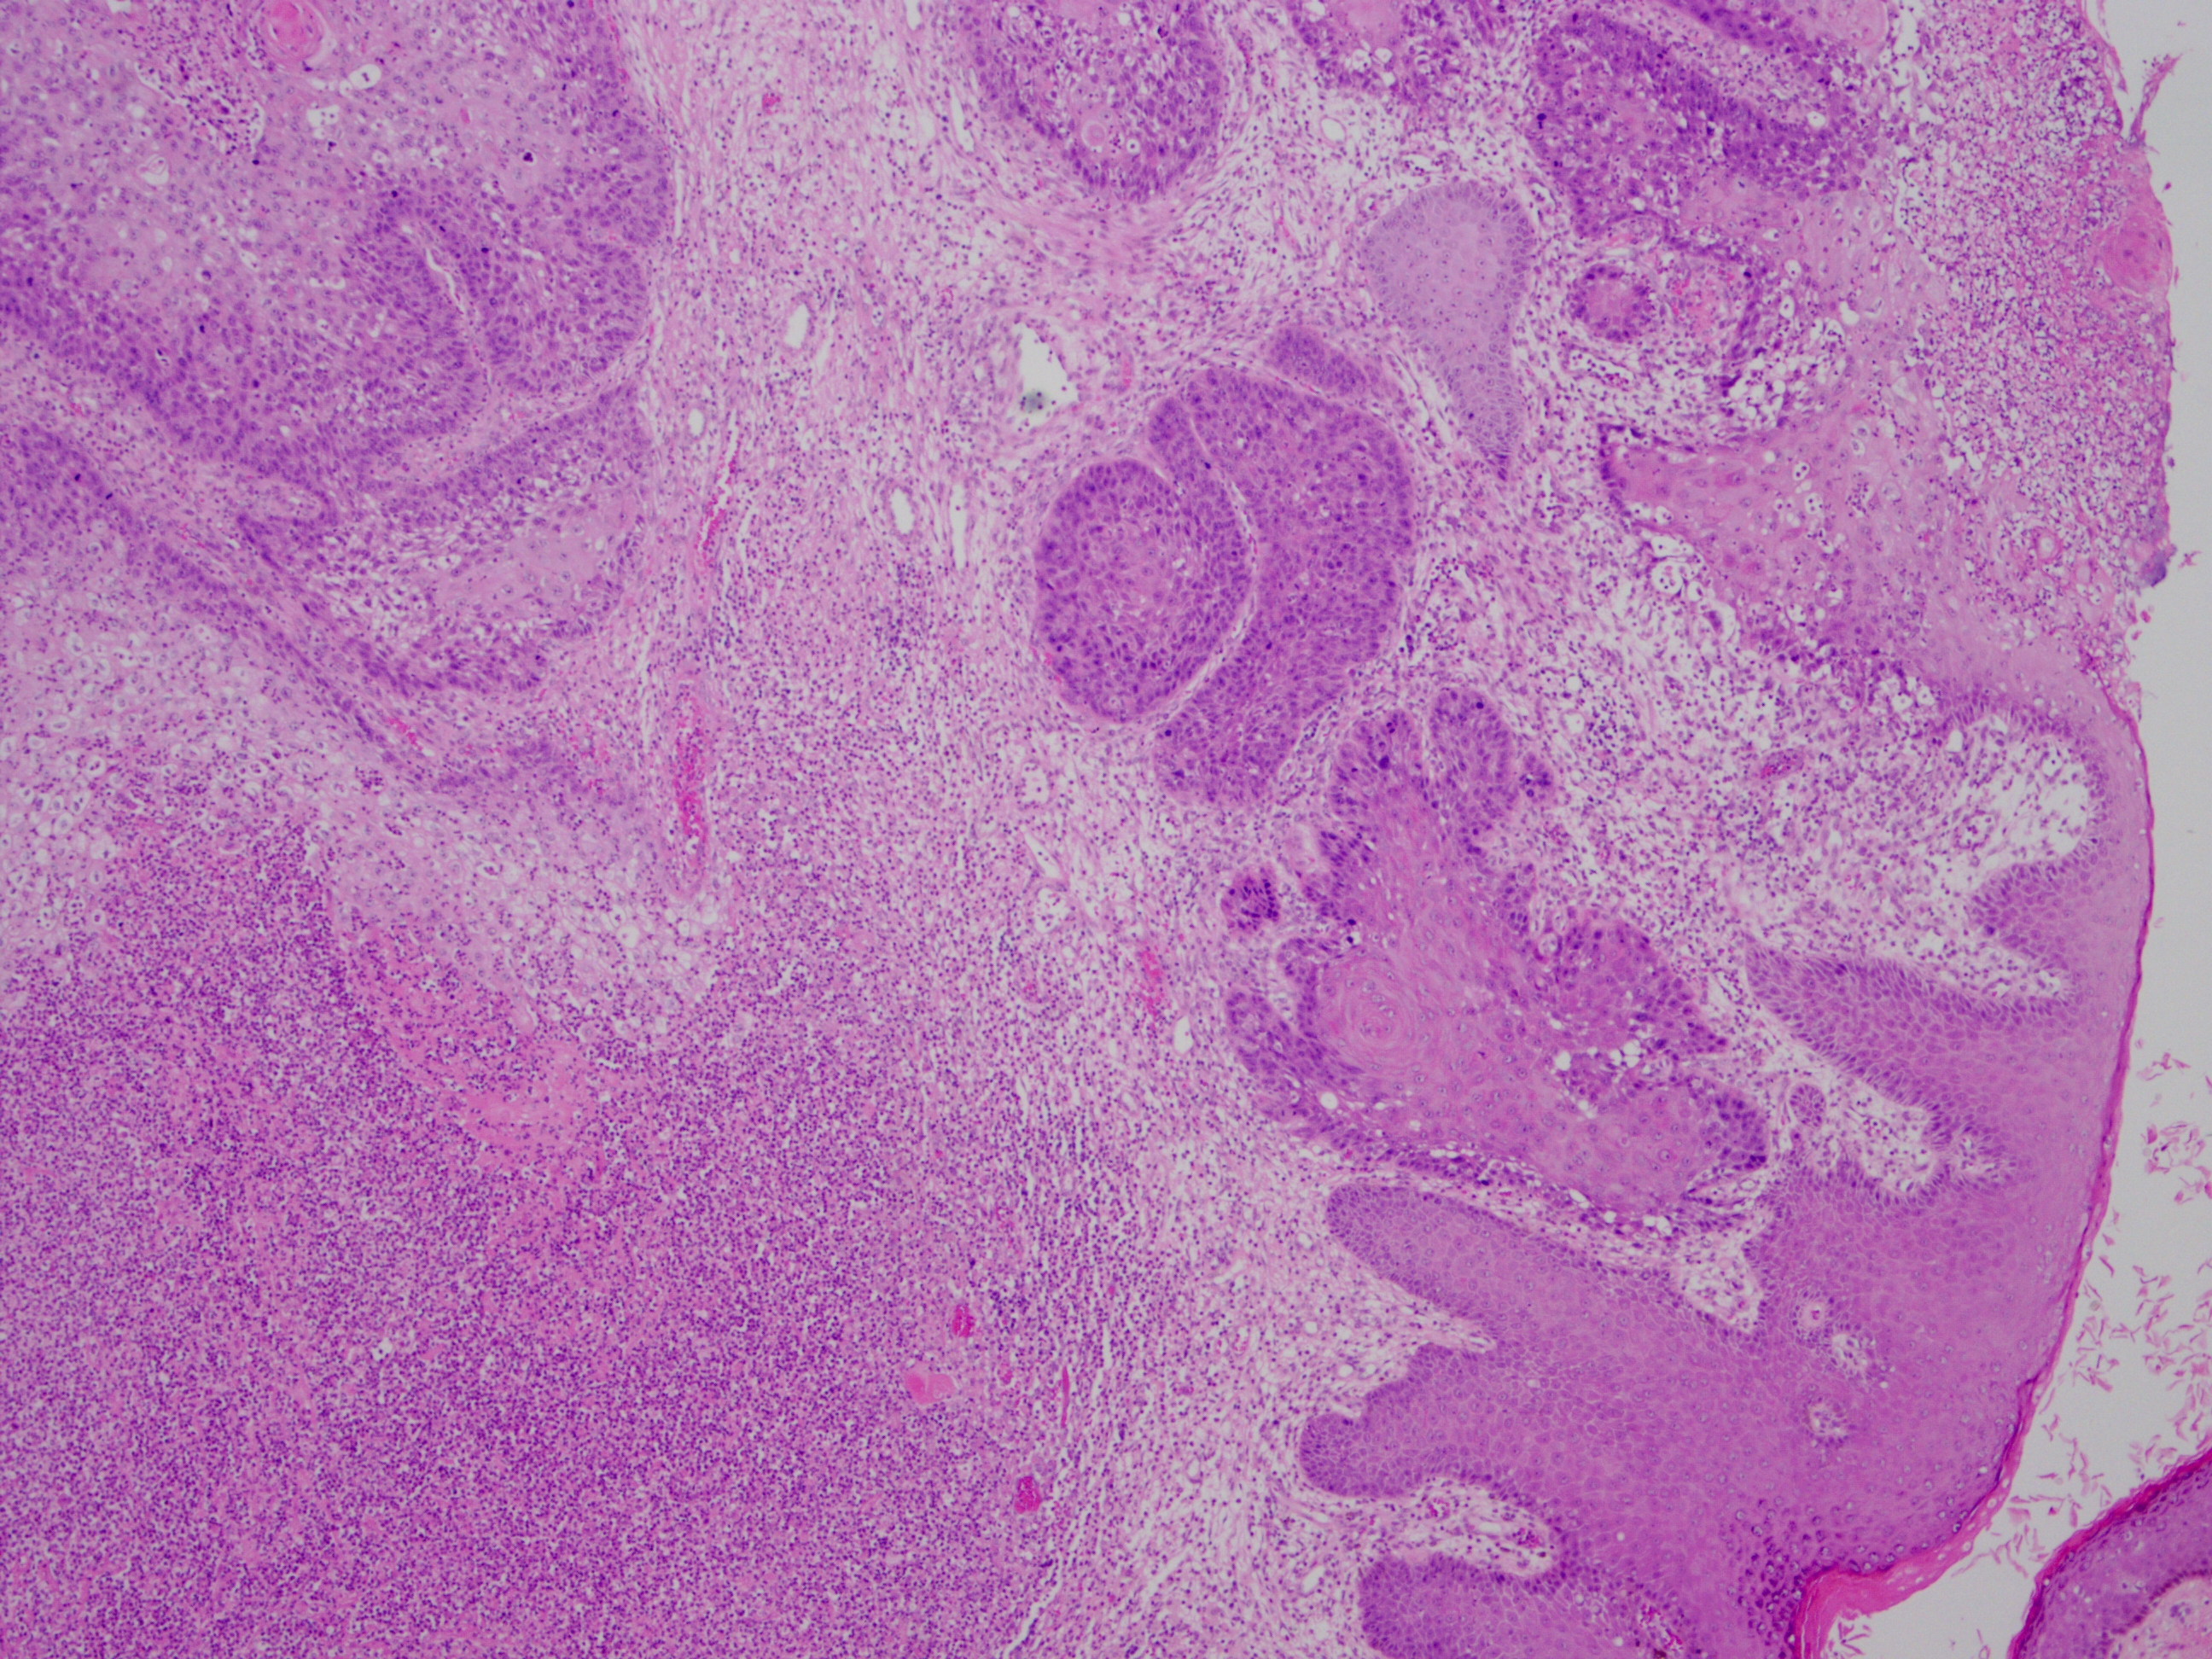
(H&E, original magnification x40)
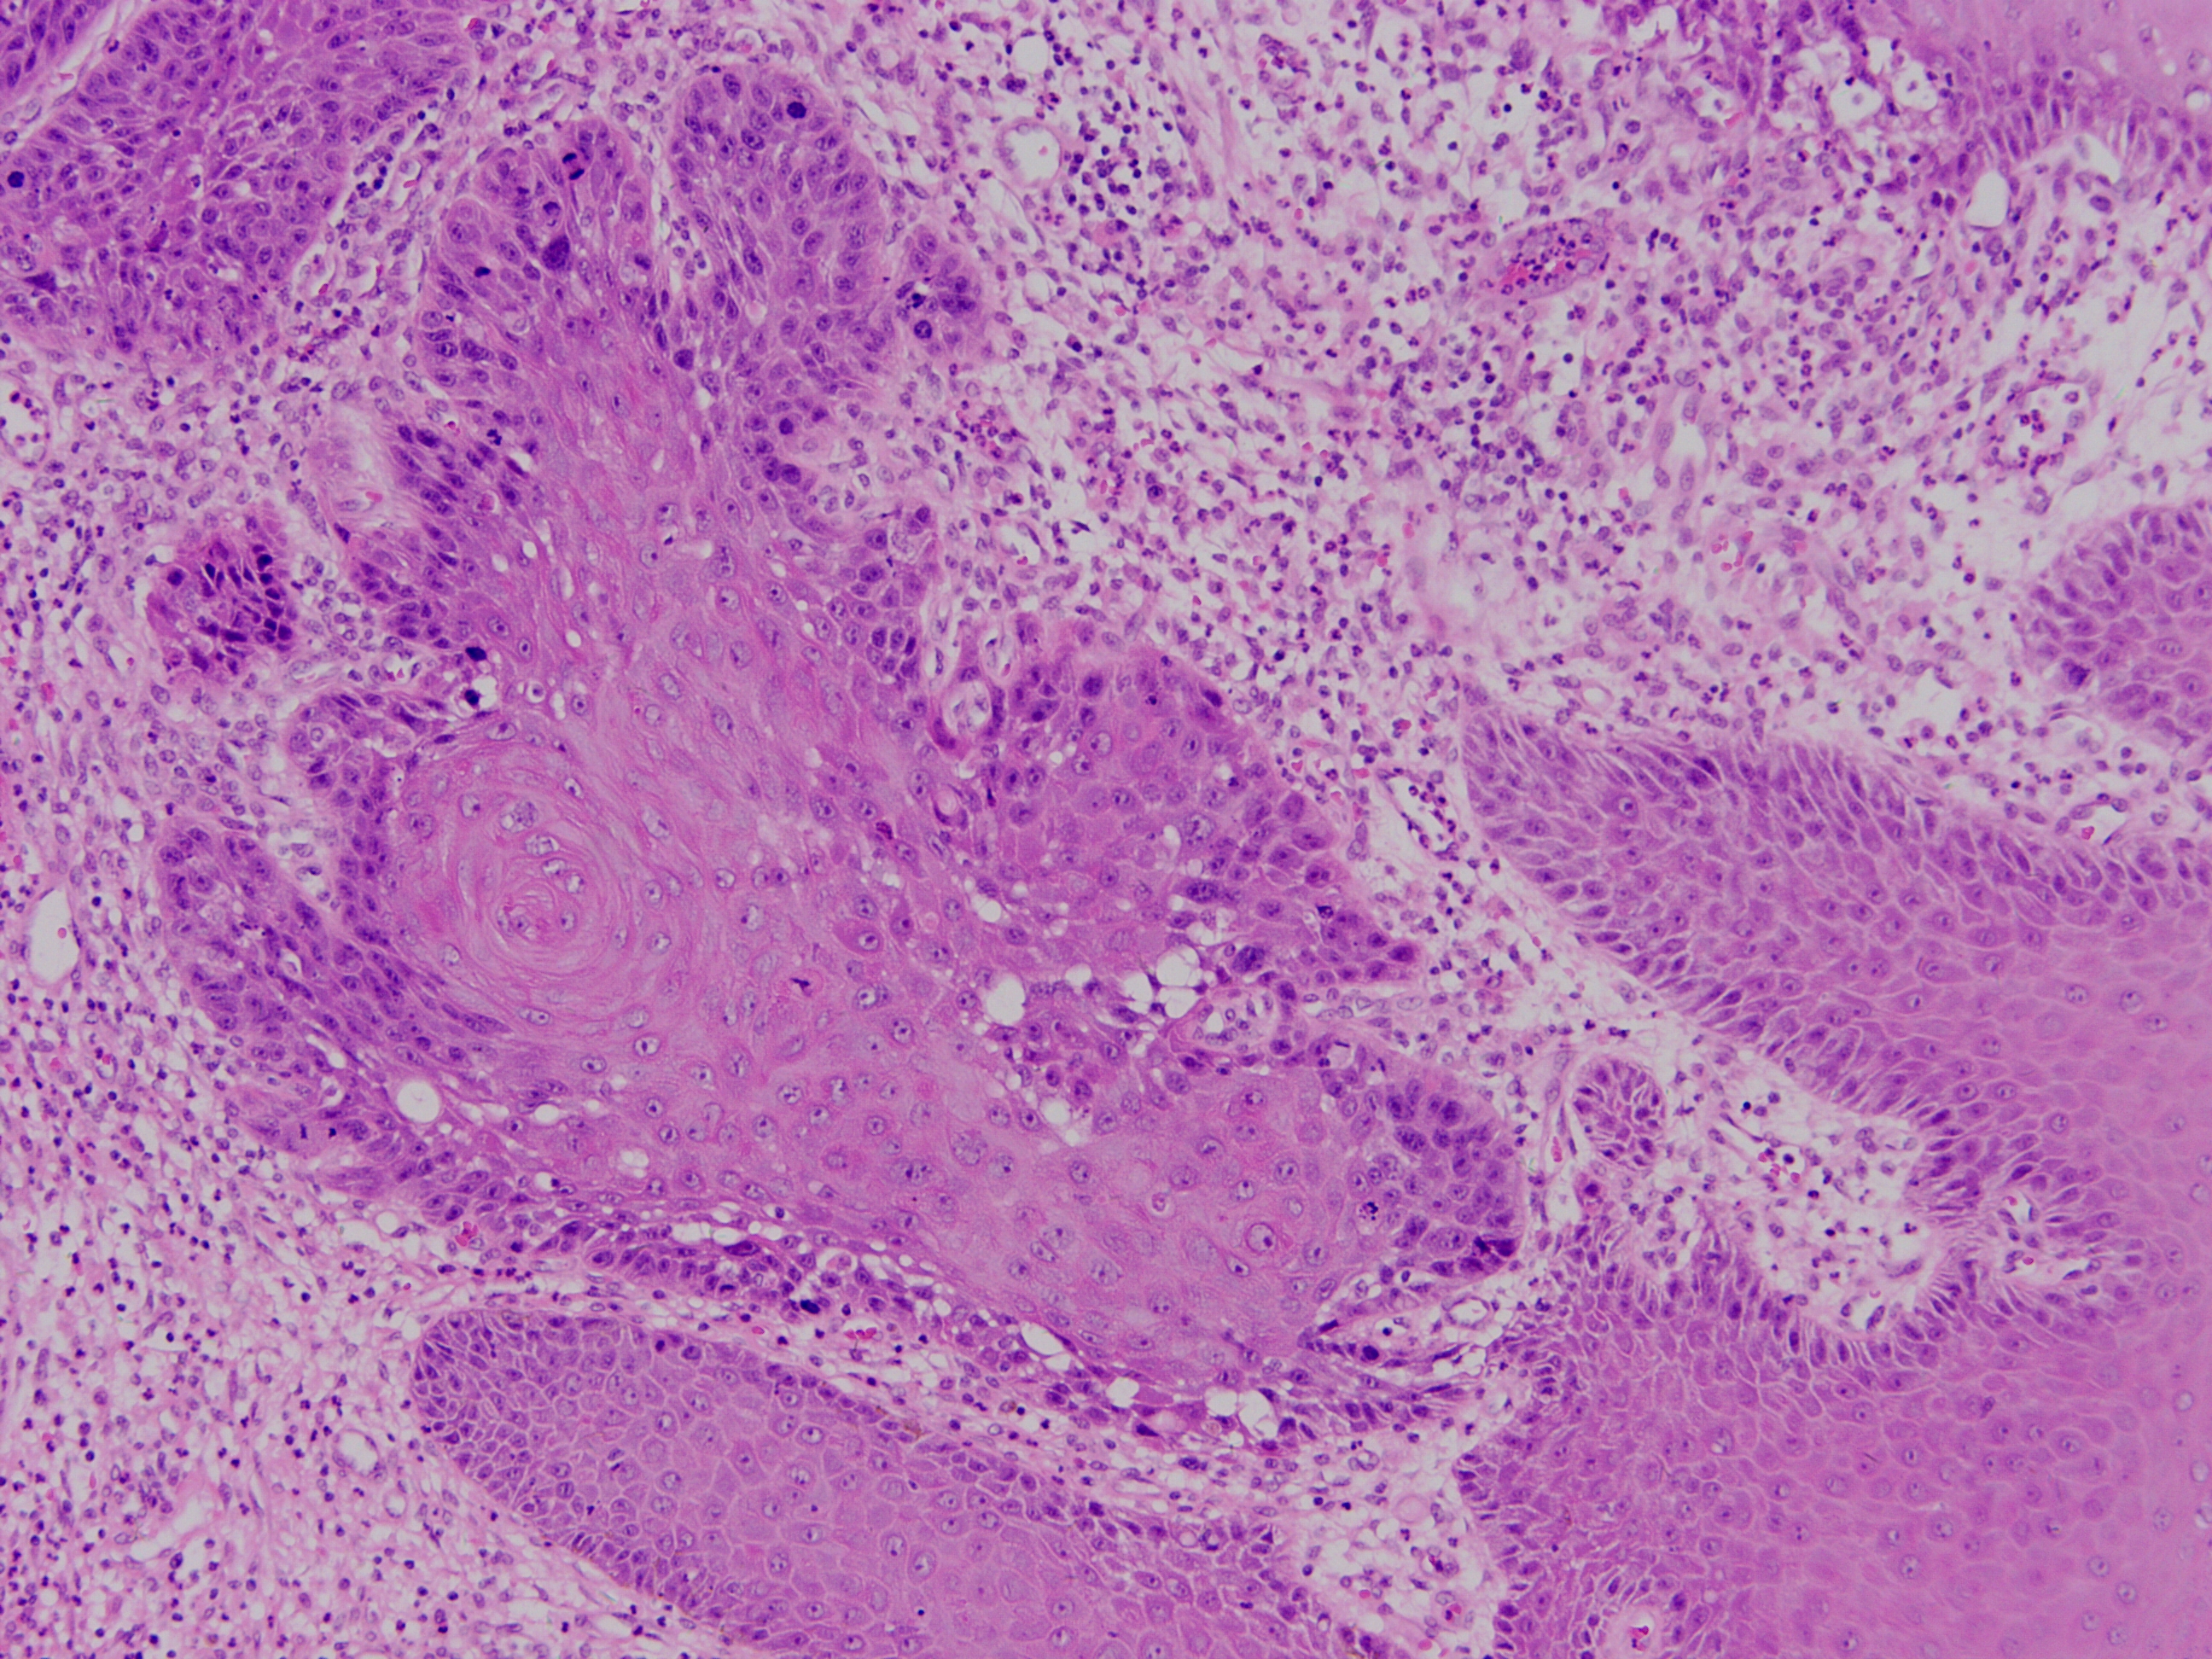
(H&E, original magnification x100)
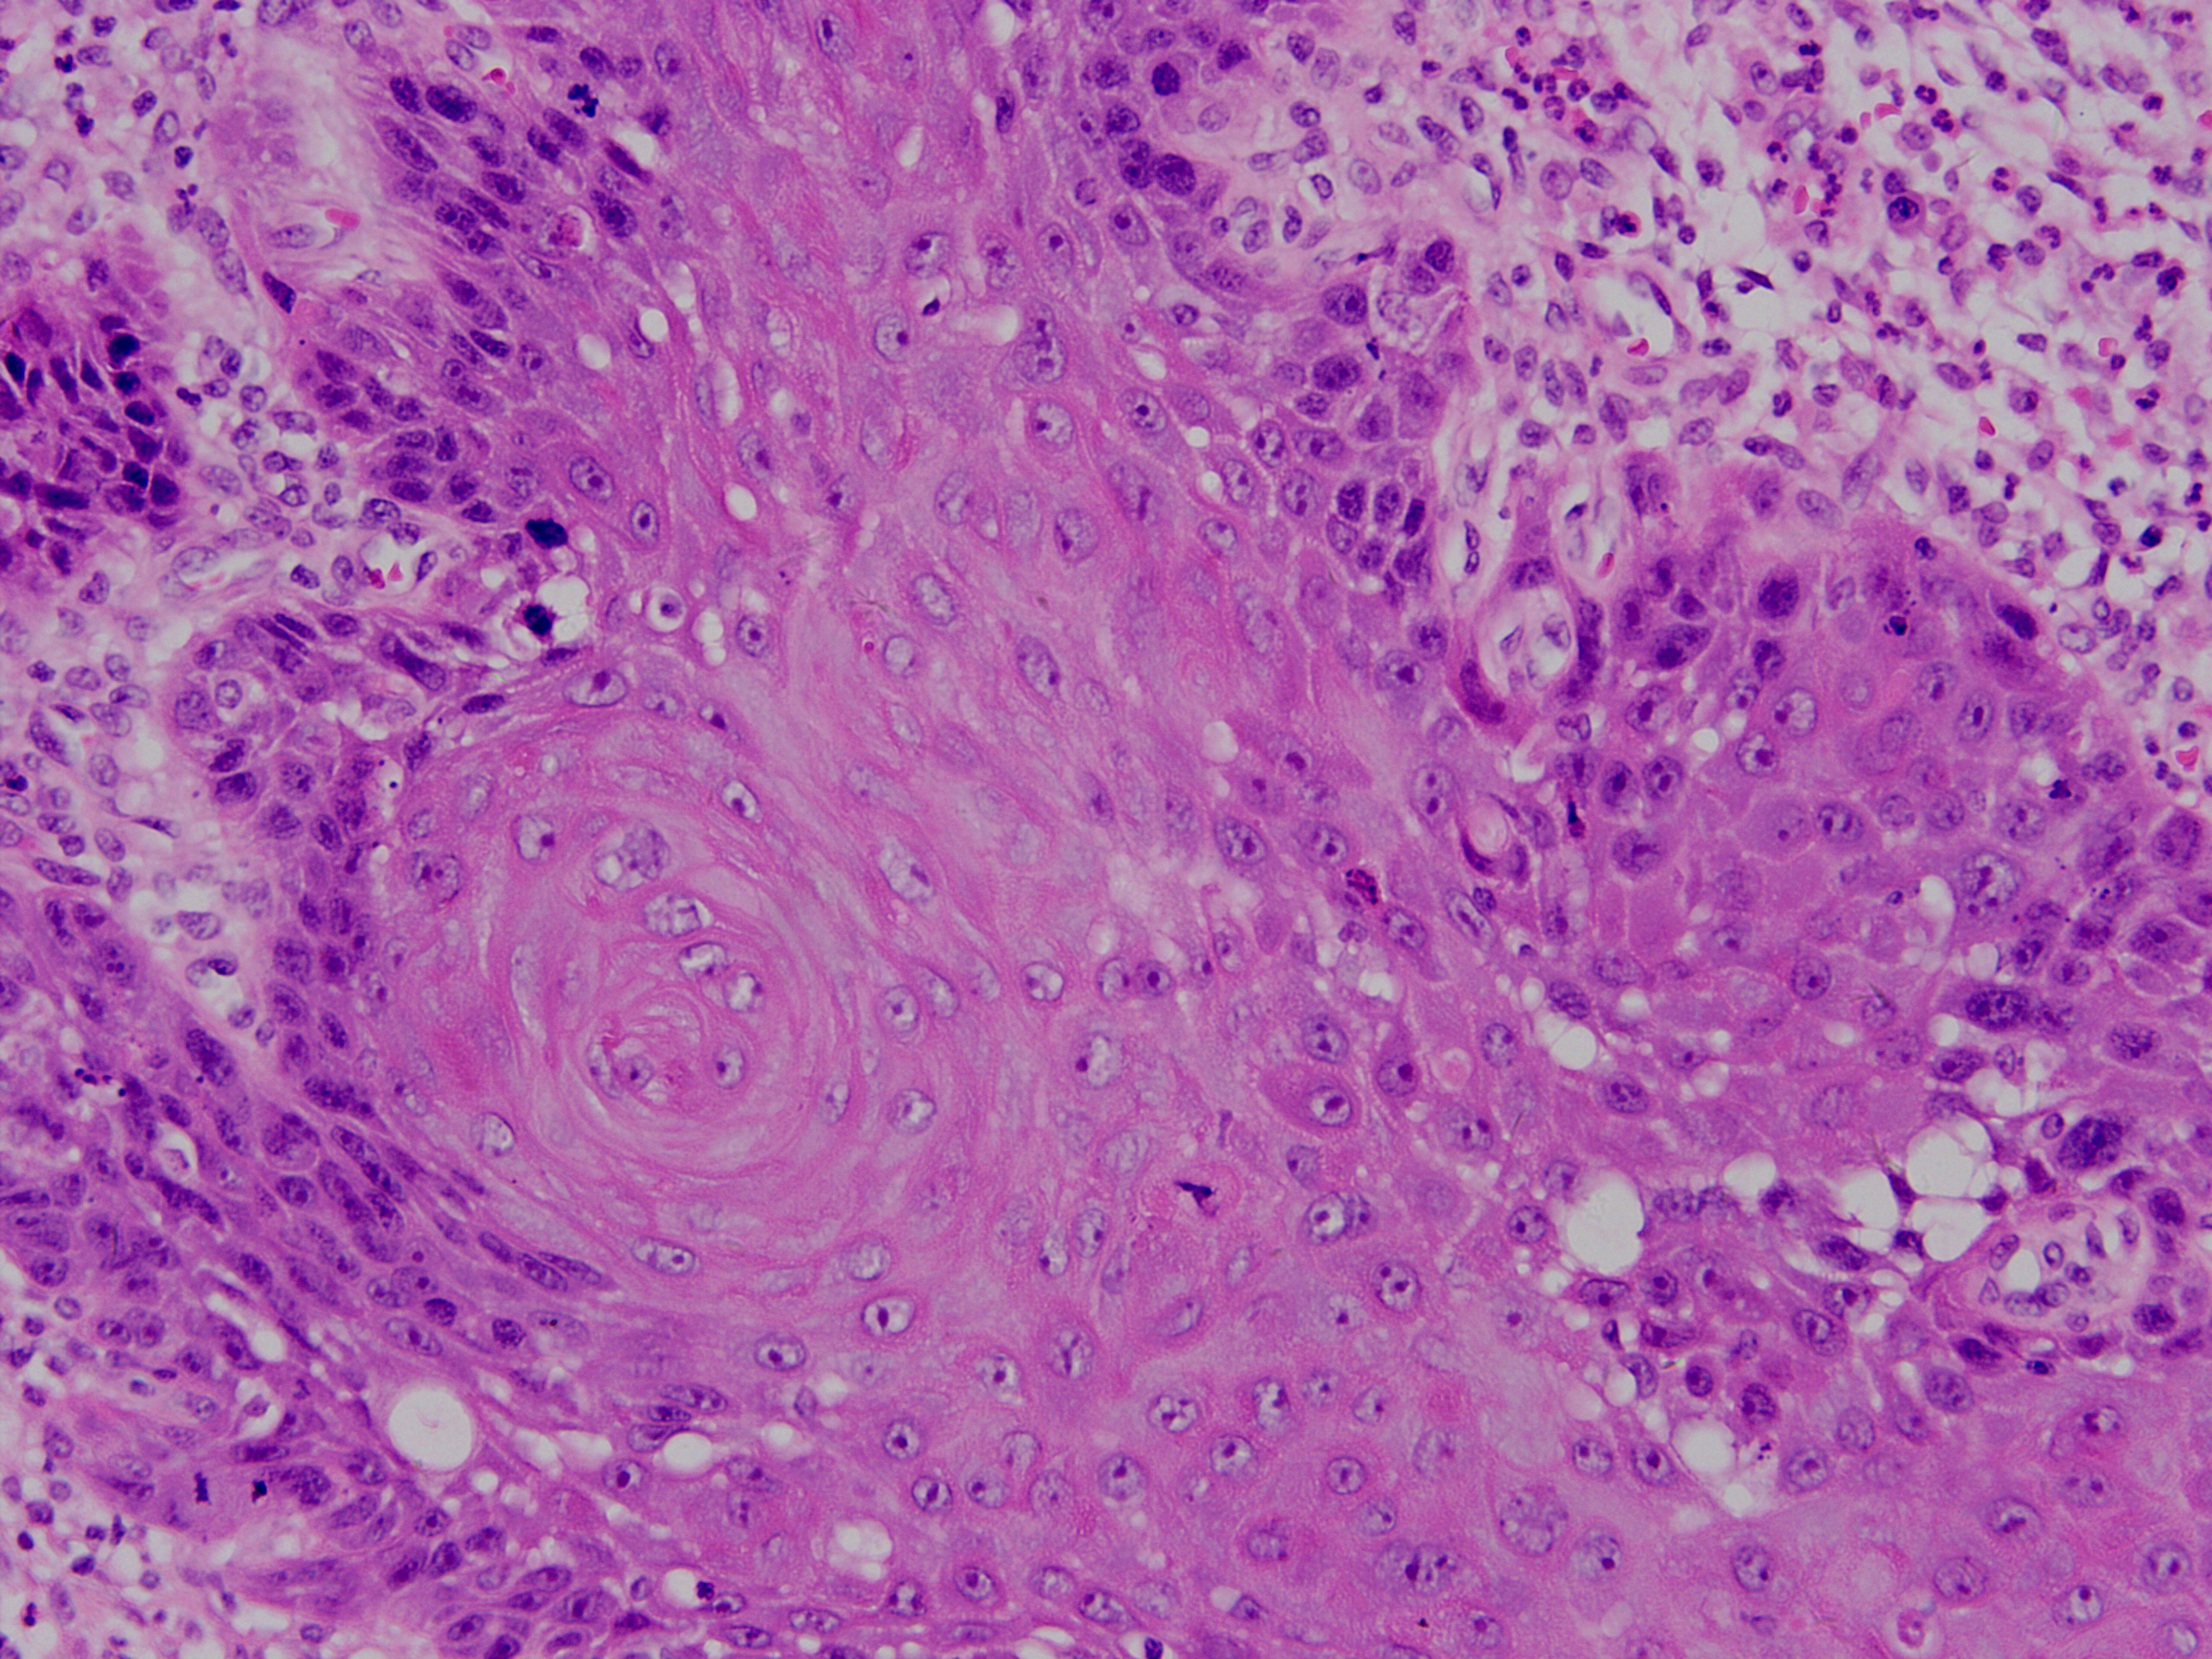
(H&E, original magnification x200)
H&E-stained tissue from a patient who had surgery for a lesion of the buccal mucosa. The photos show the tumor.
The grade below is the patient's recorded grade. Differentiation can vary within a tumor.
{"diagnosis": "oral squamous cell carcinoma", "differentiation": "moderately differentiated"}